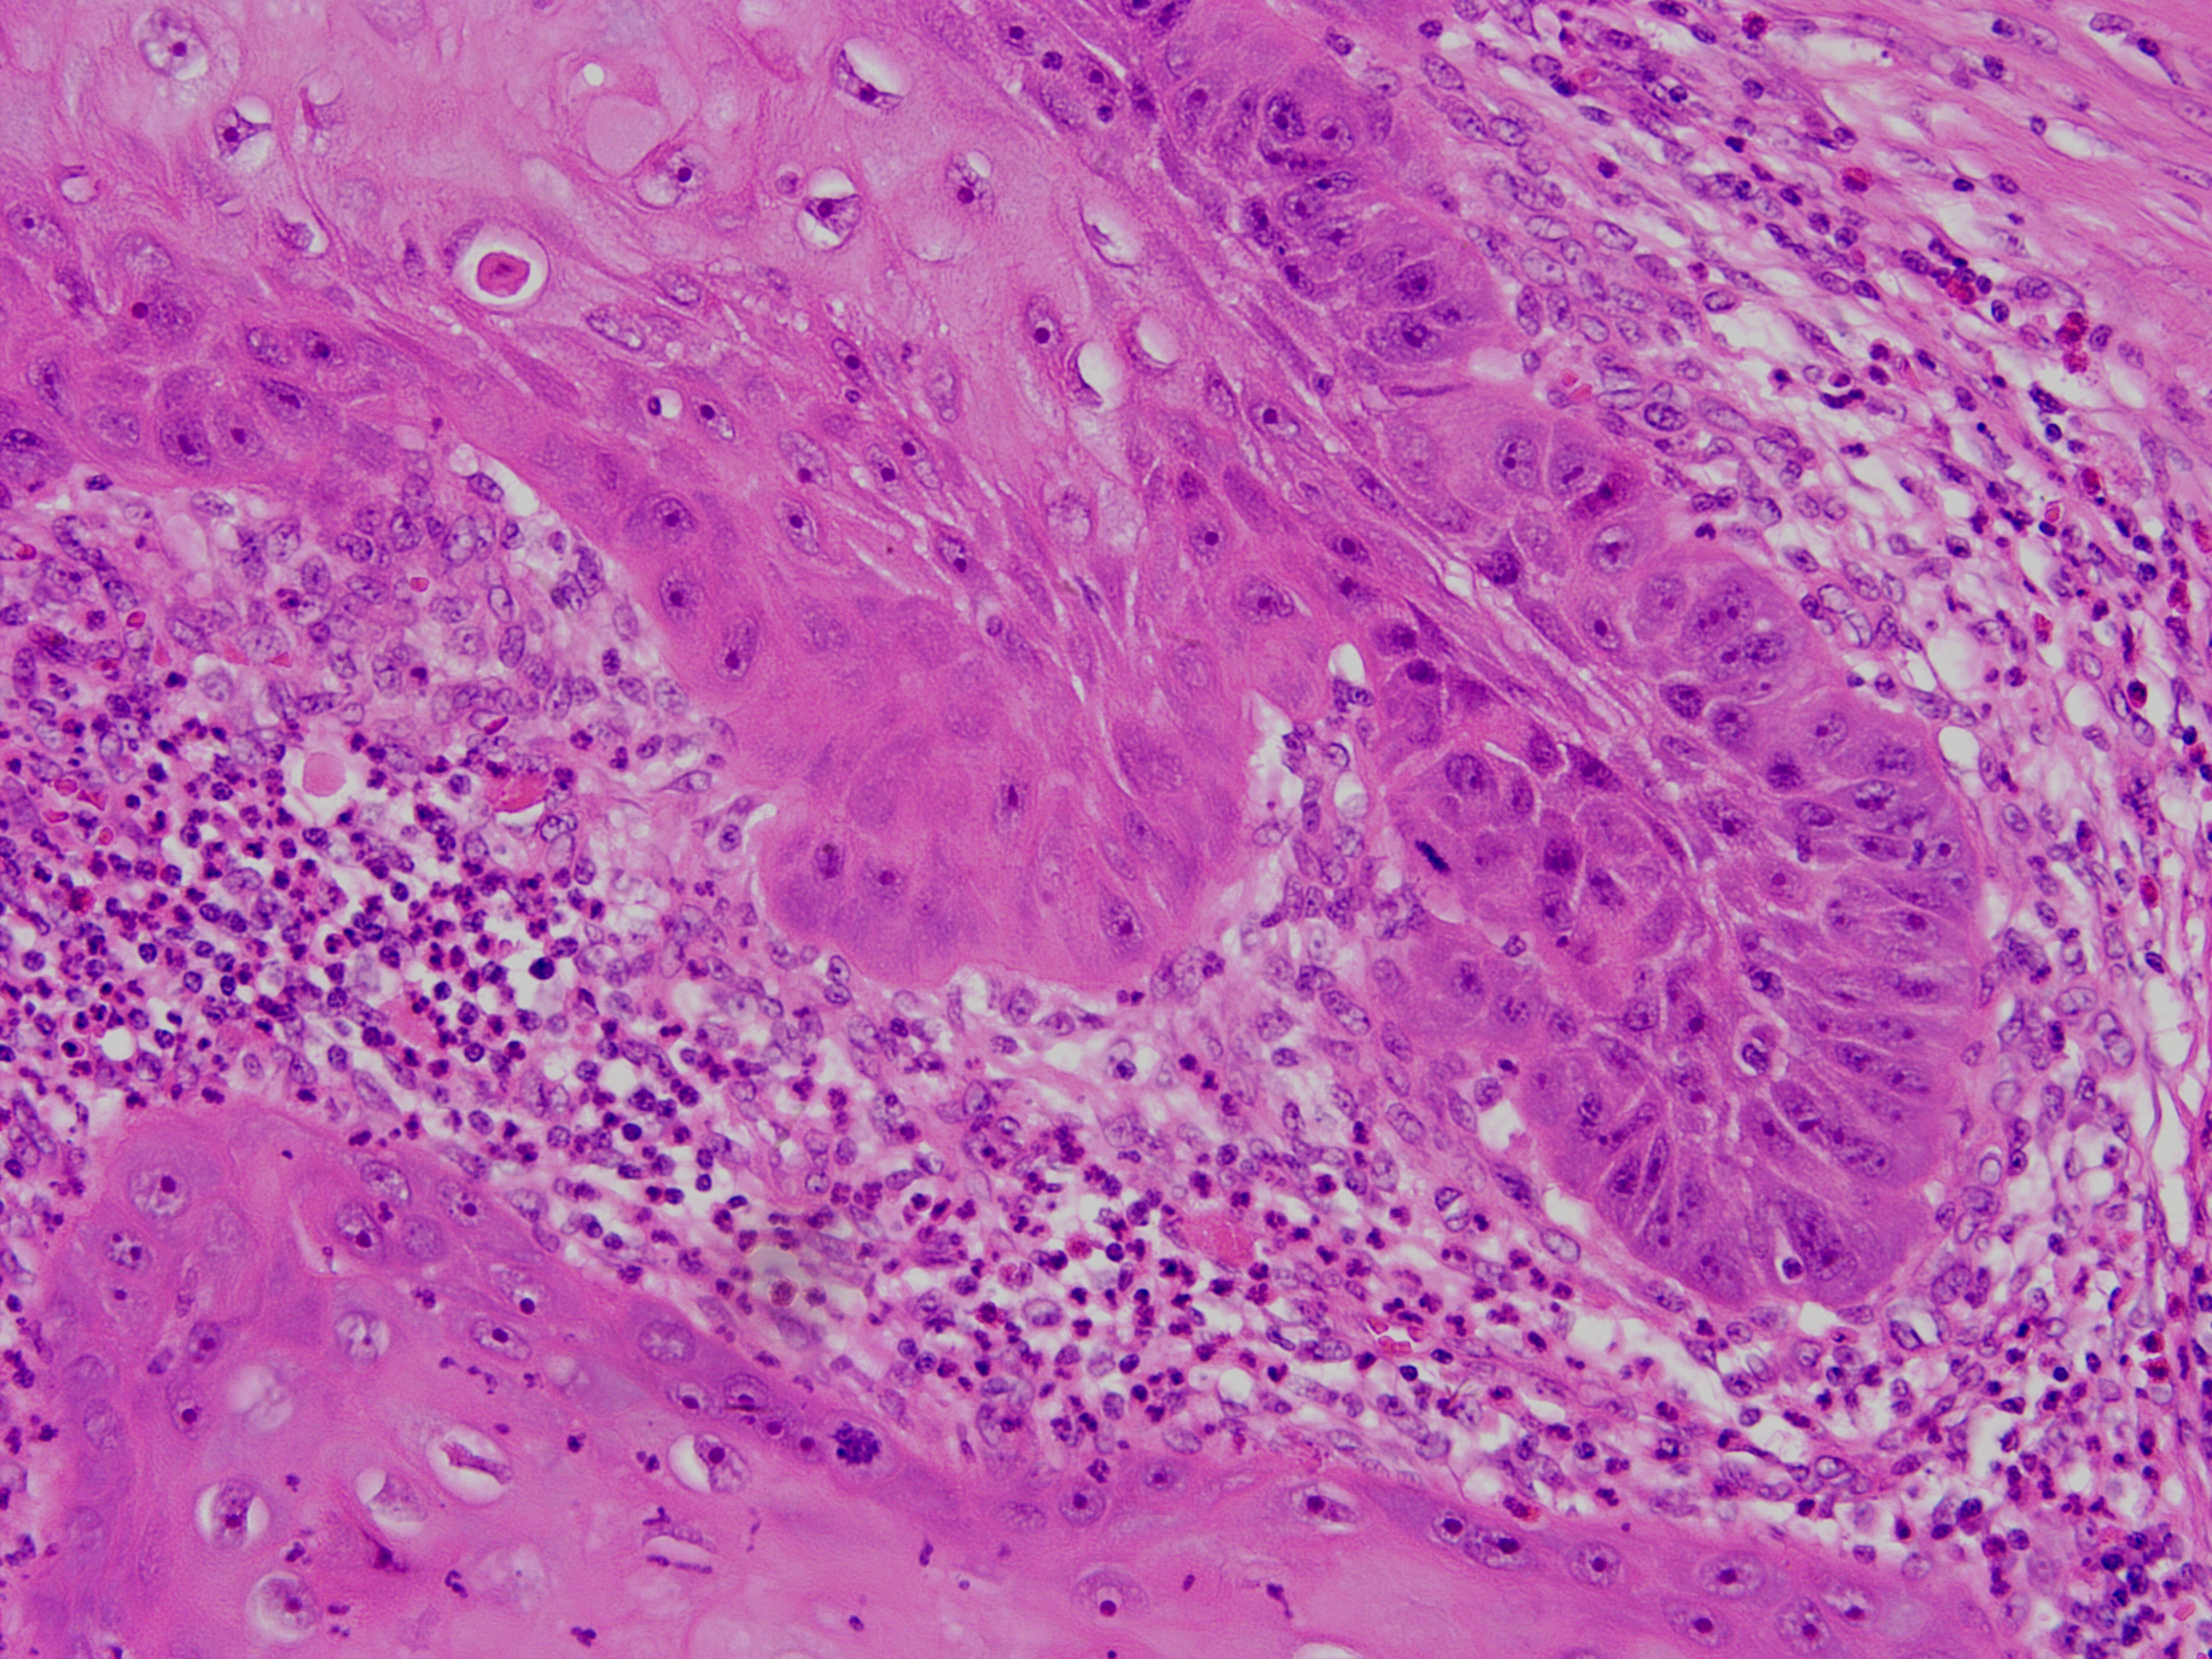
(H&E, total magnification 200×)
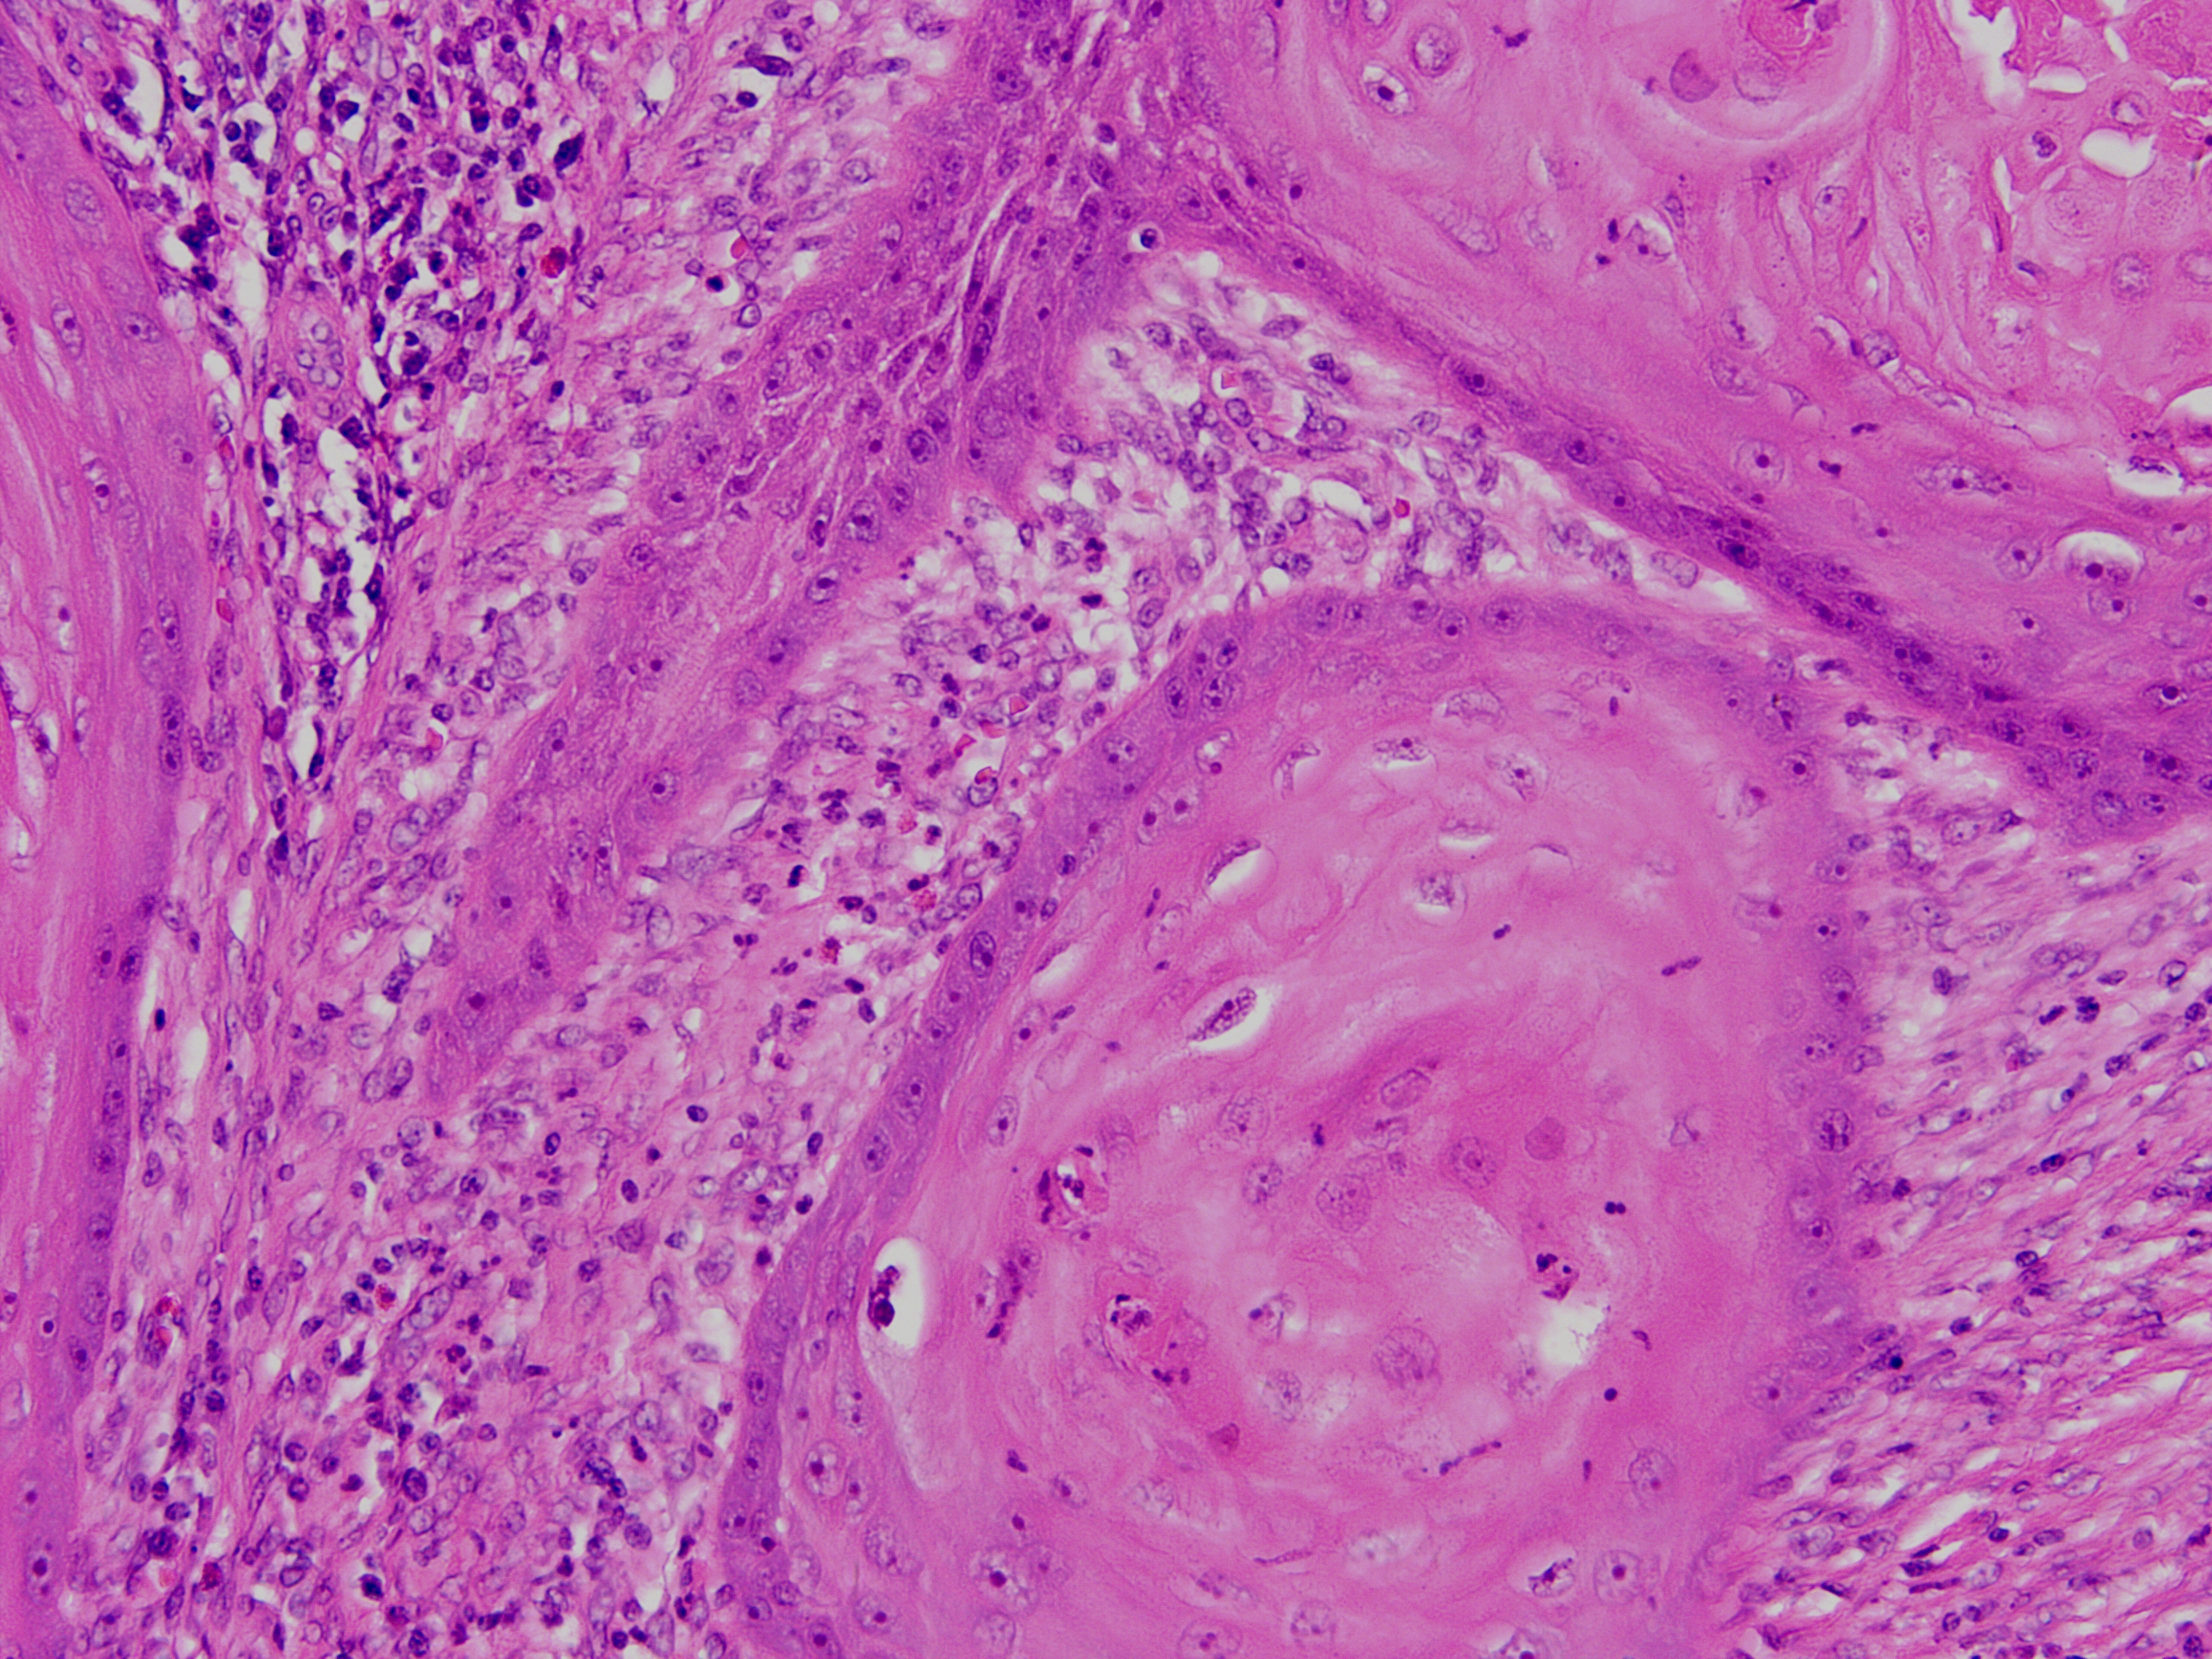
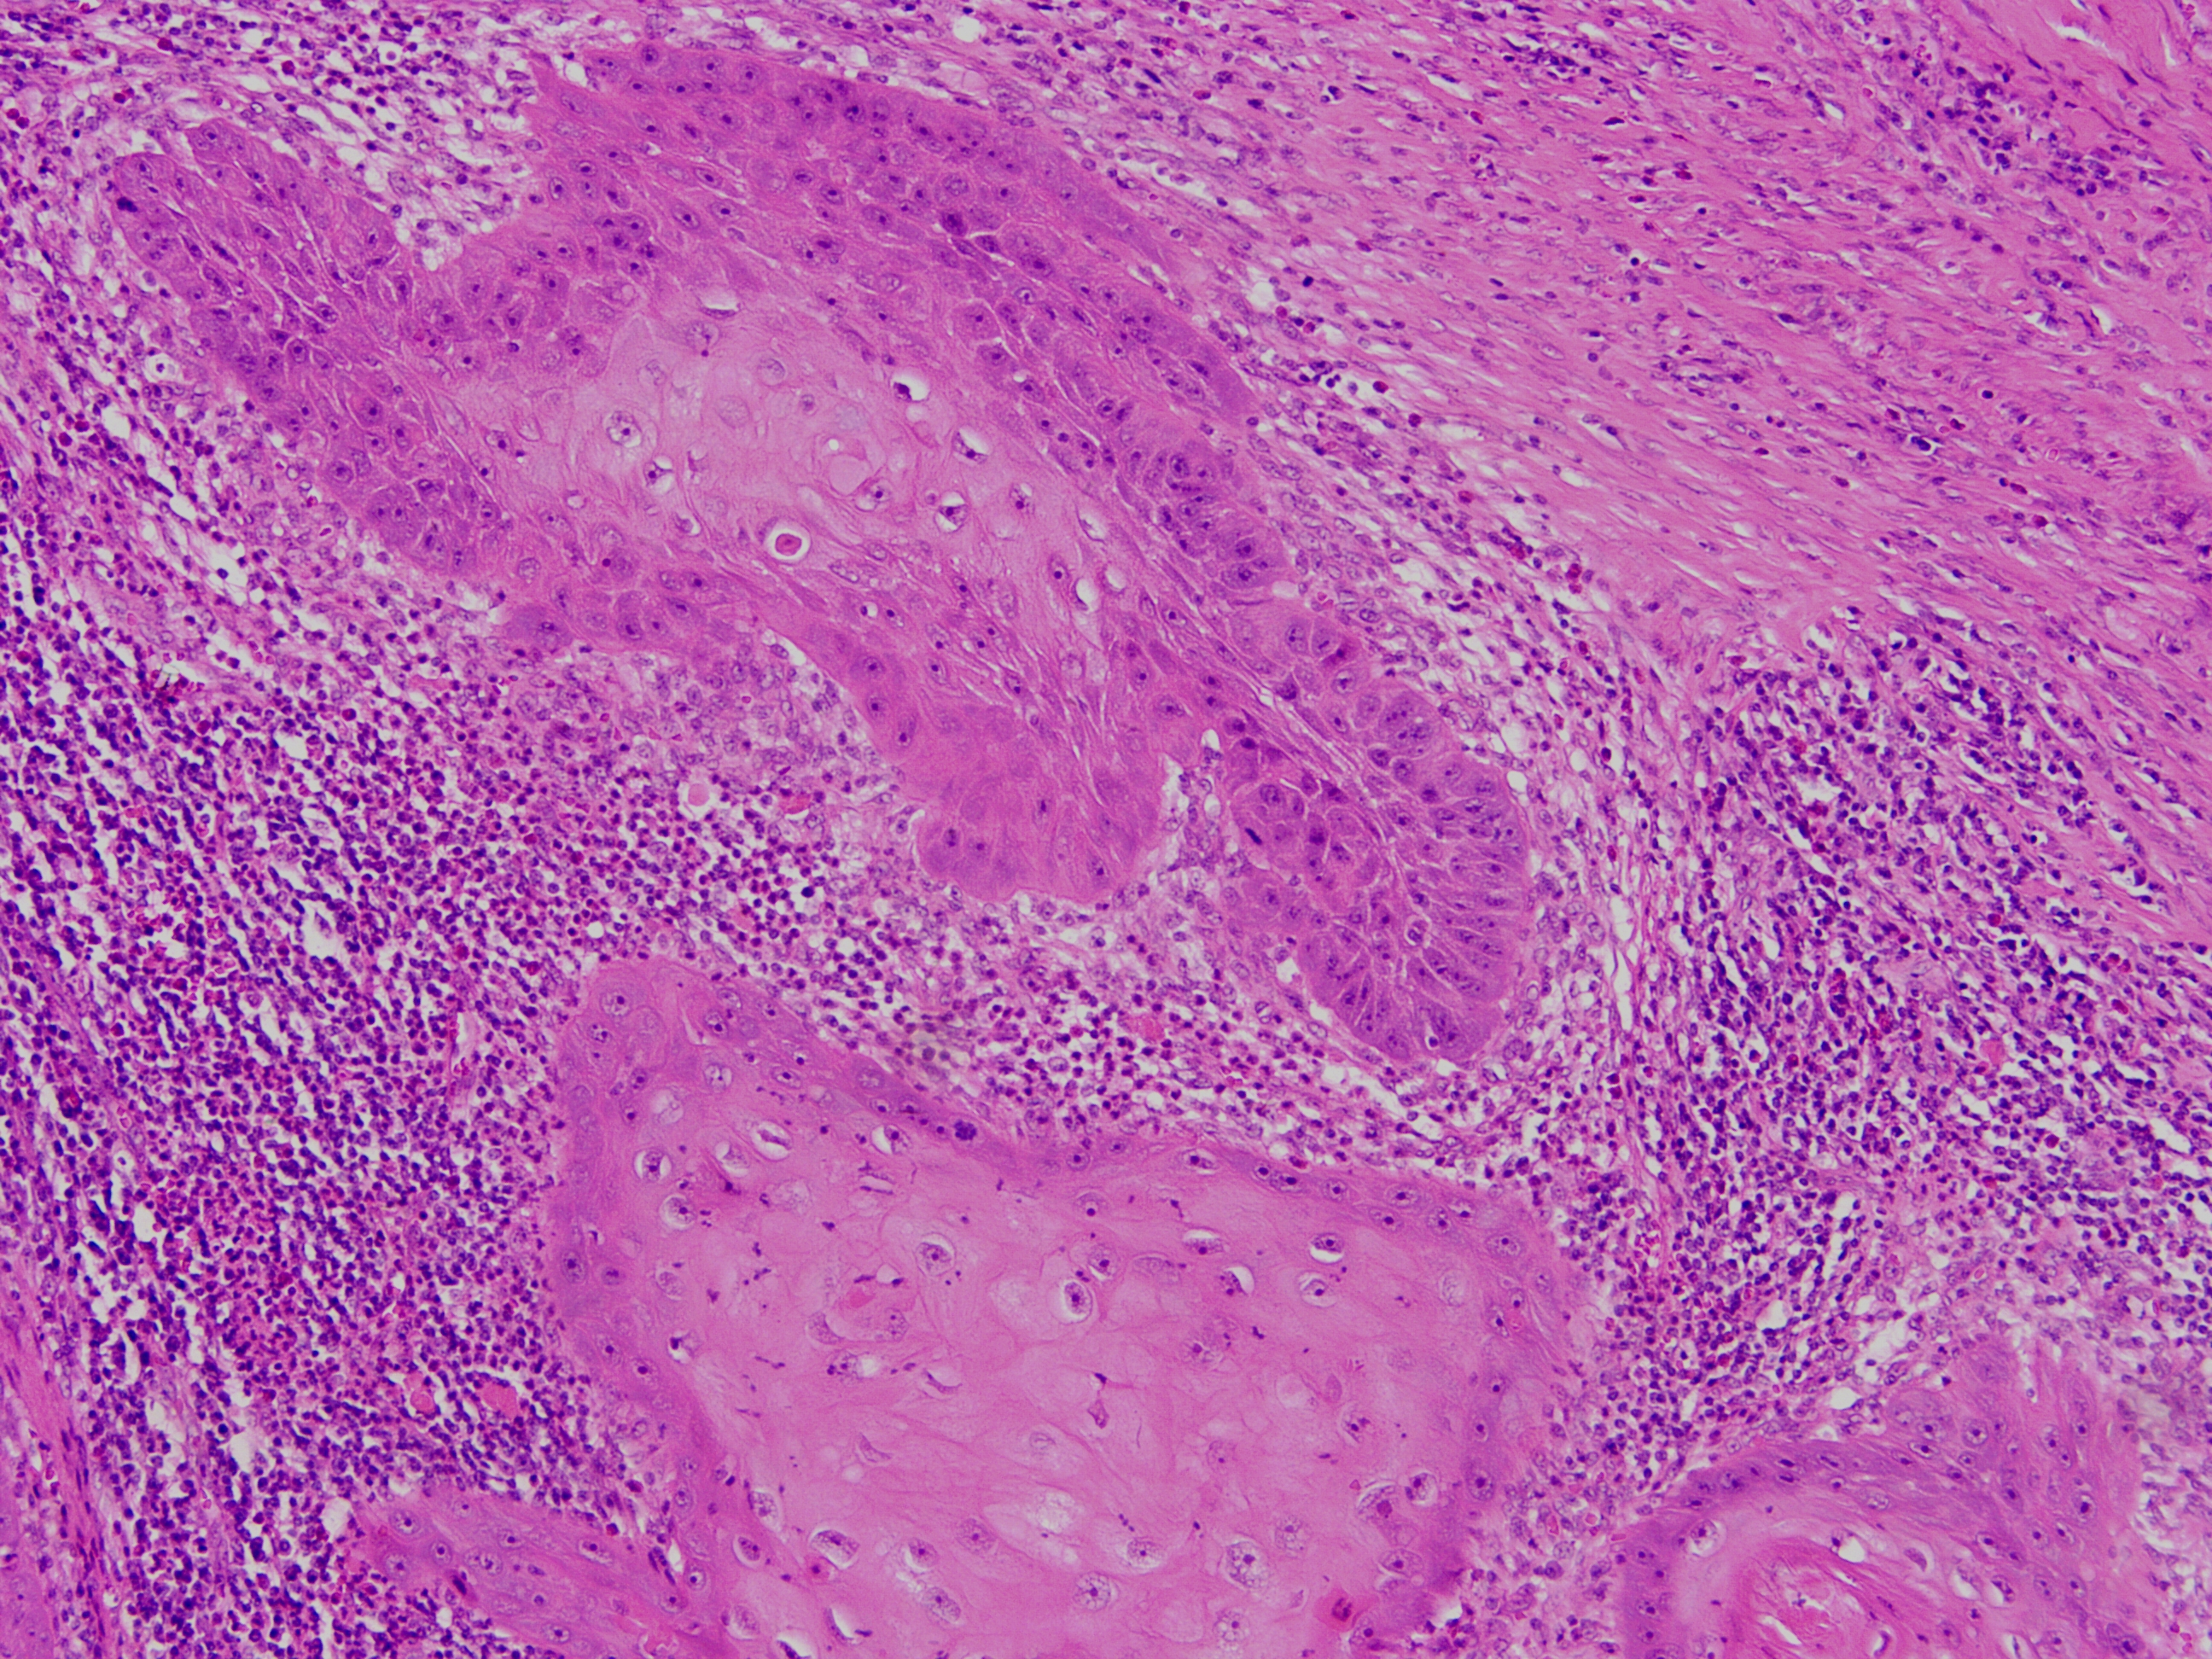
(H&E, total magnification 100×)
Hematoxylin and eosin section from the gingiva or jaw, with the center of the lesion photographed through the microscope.
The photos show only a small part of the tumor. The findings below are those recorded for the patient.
Diagnosis: squamous cell carcinoma
Histologic grade: well differentiated
Perineural invasion: not noted
Vascular invasion: not noted
Lymph node metastasis: not noted
Resection margin: clear of tumor